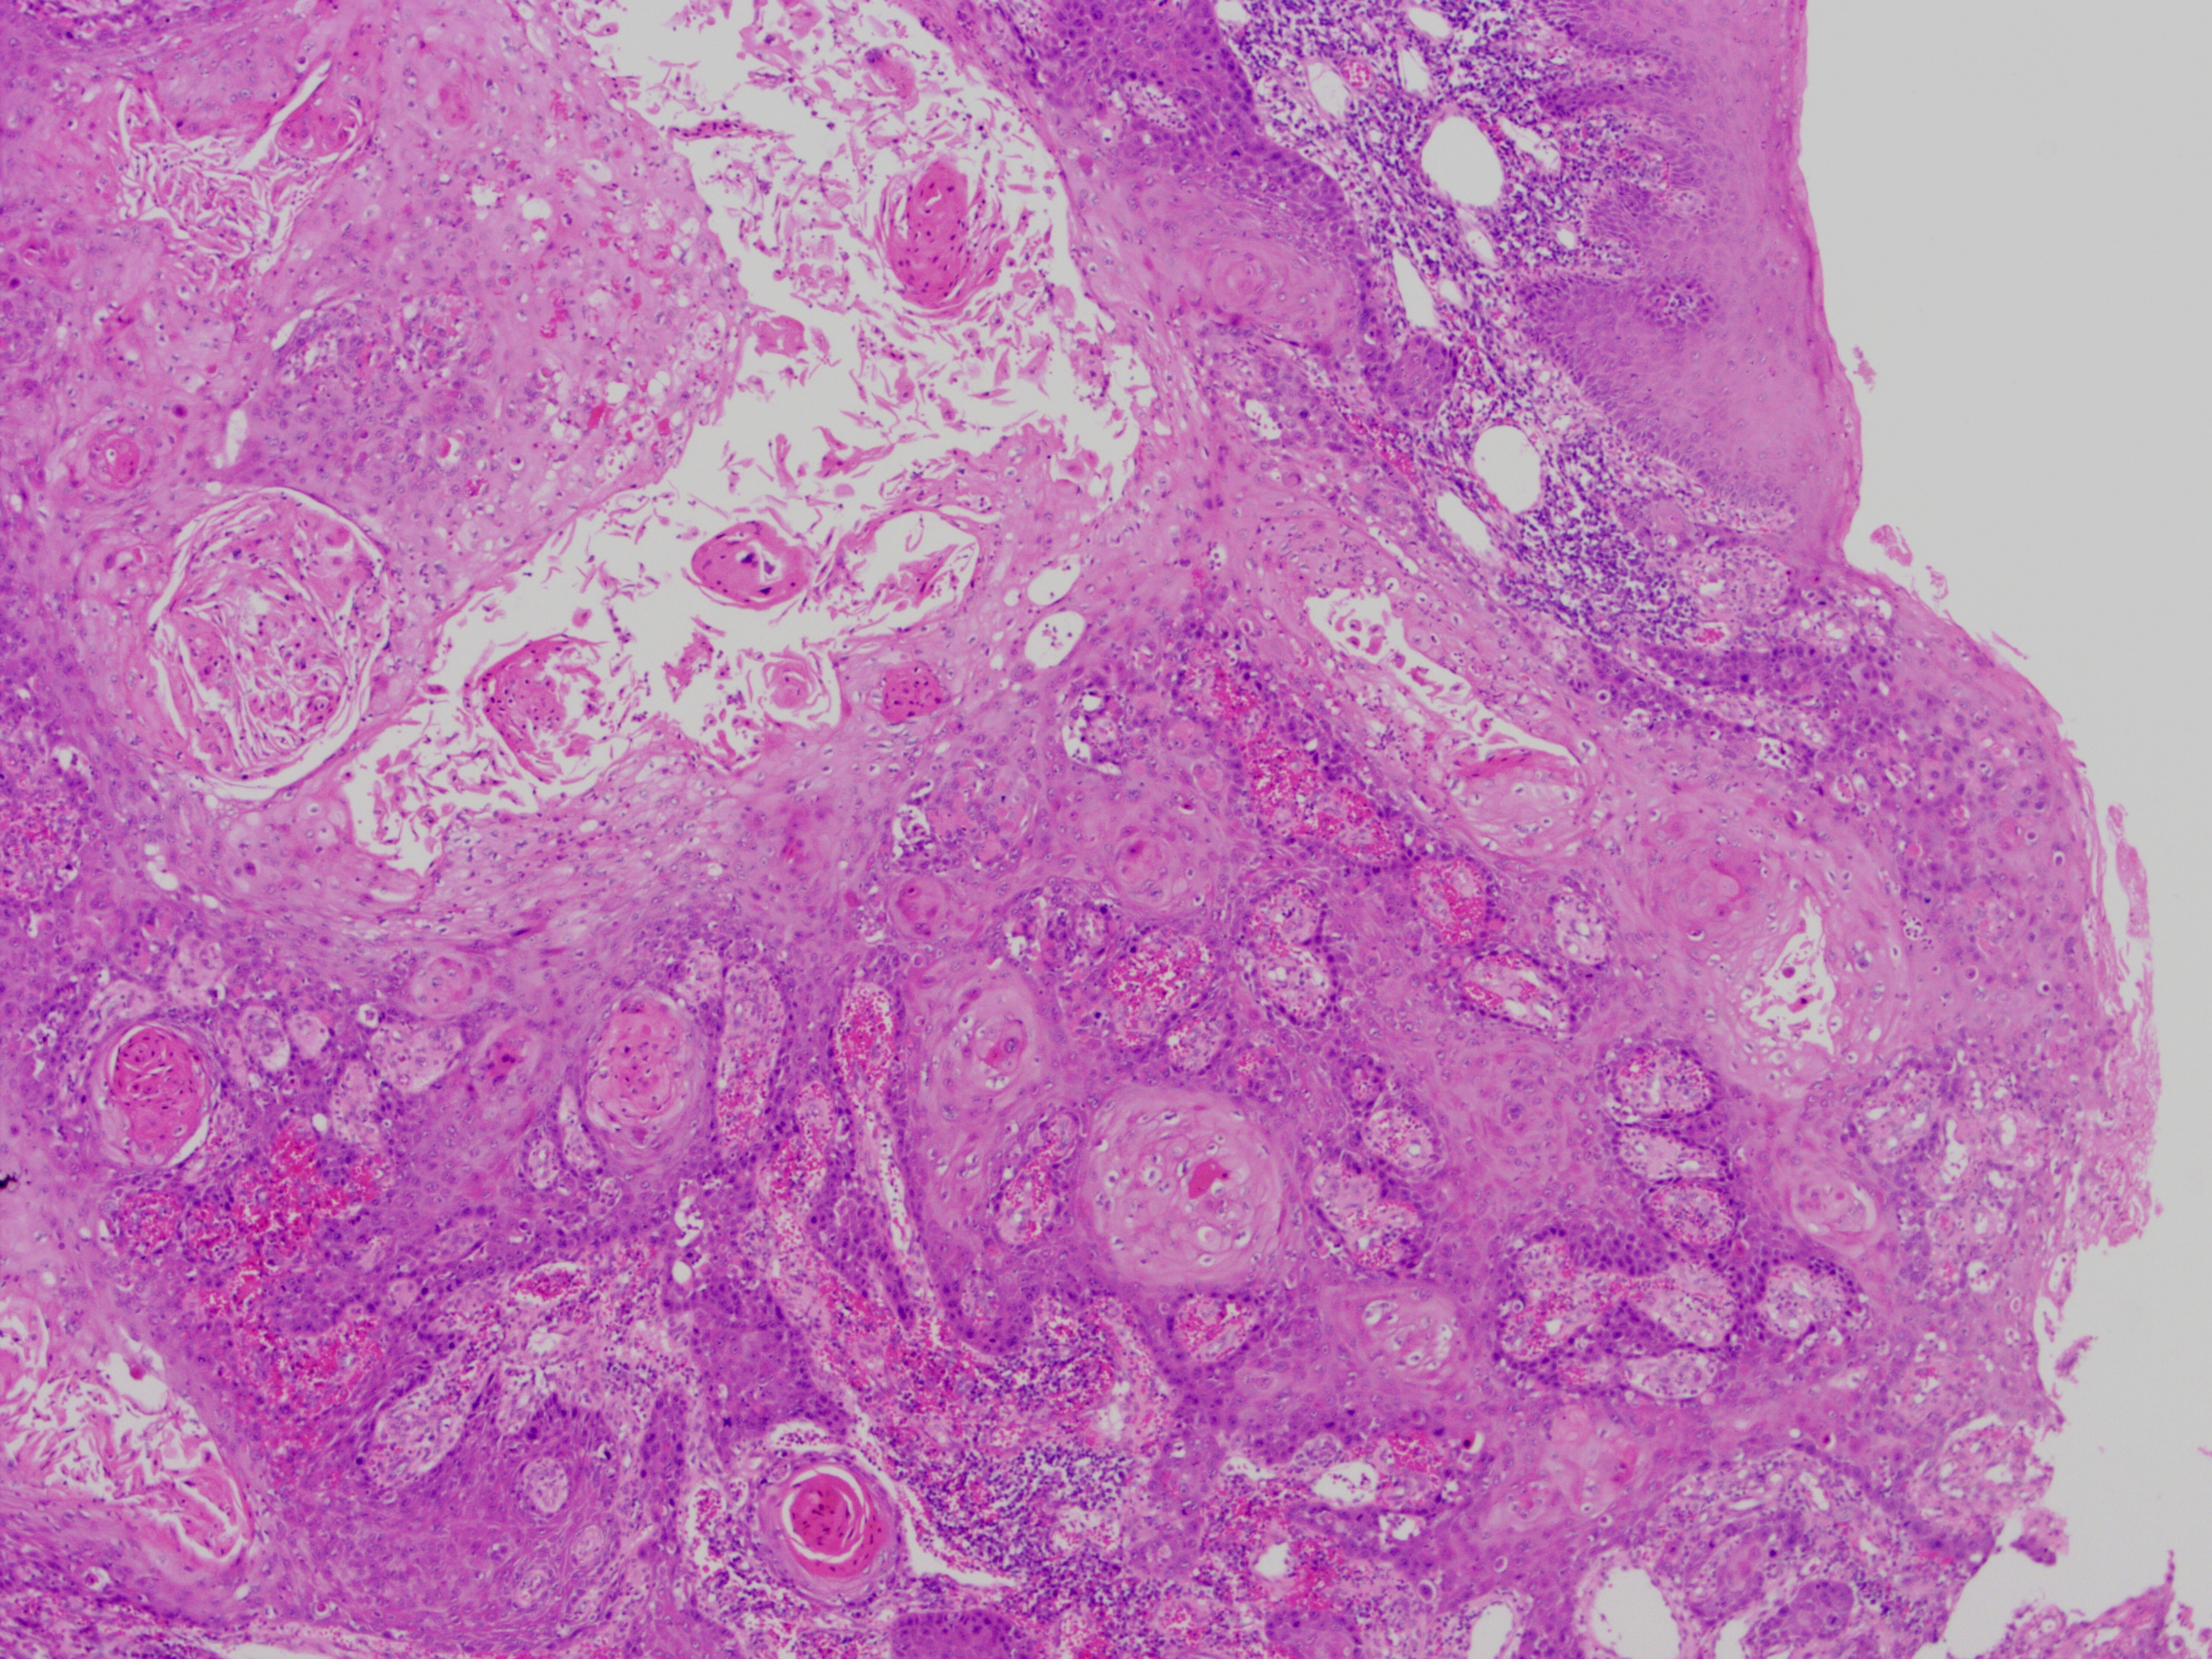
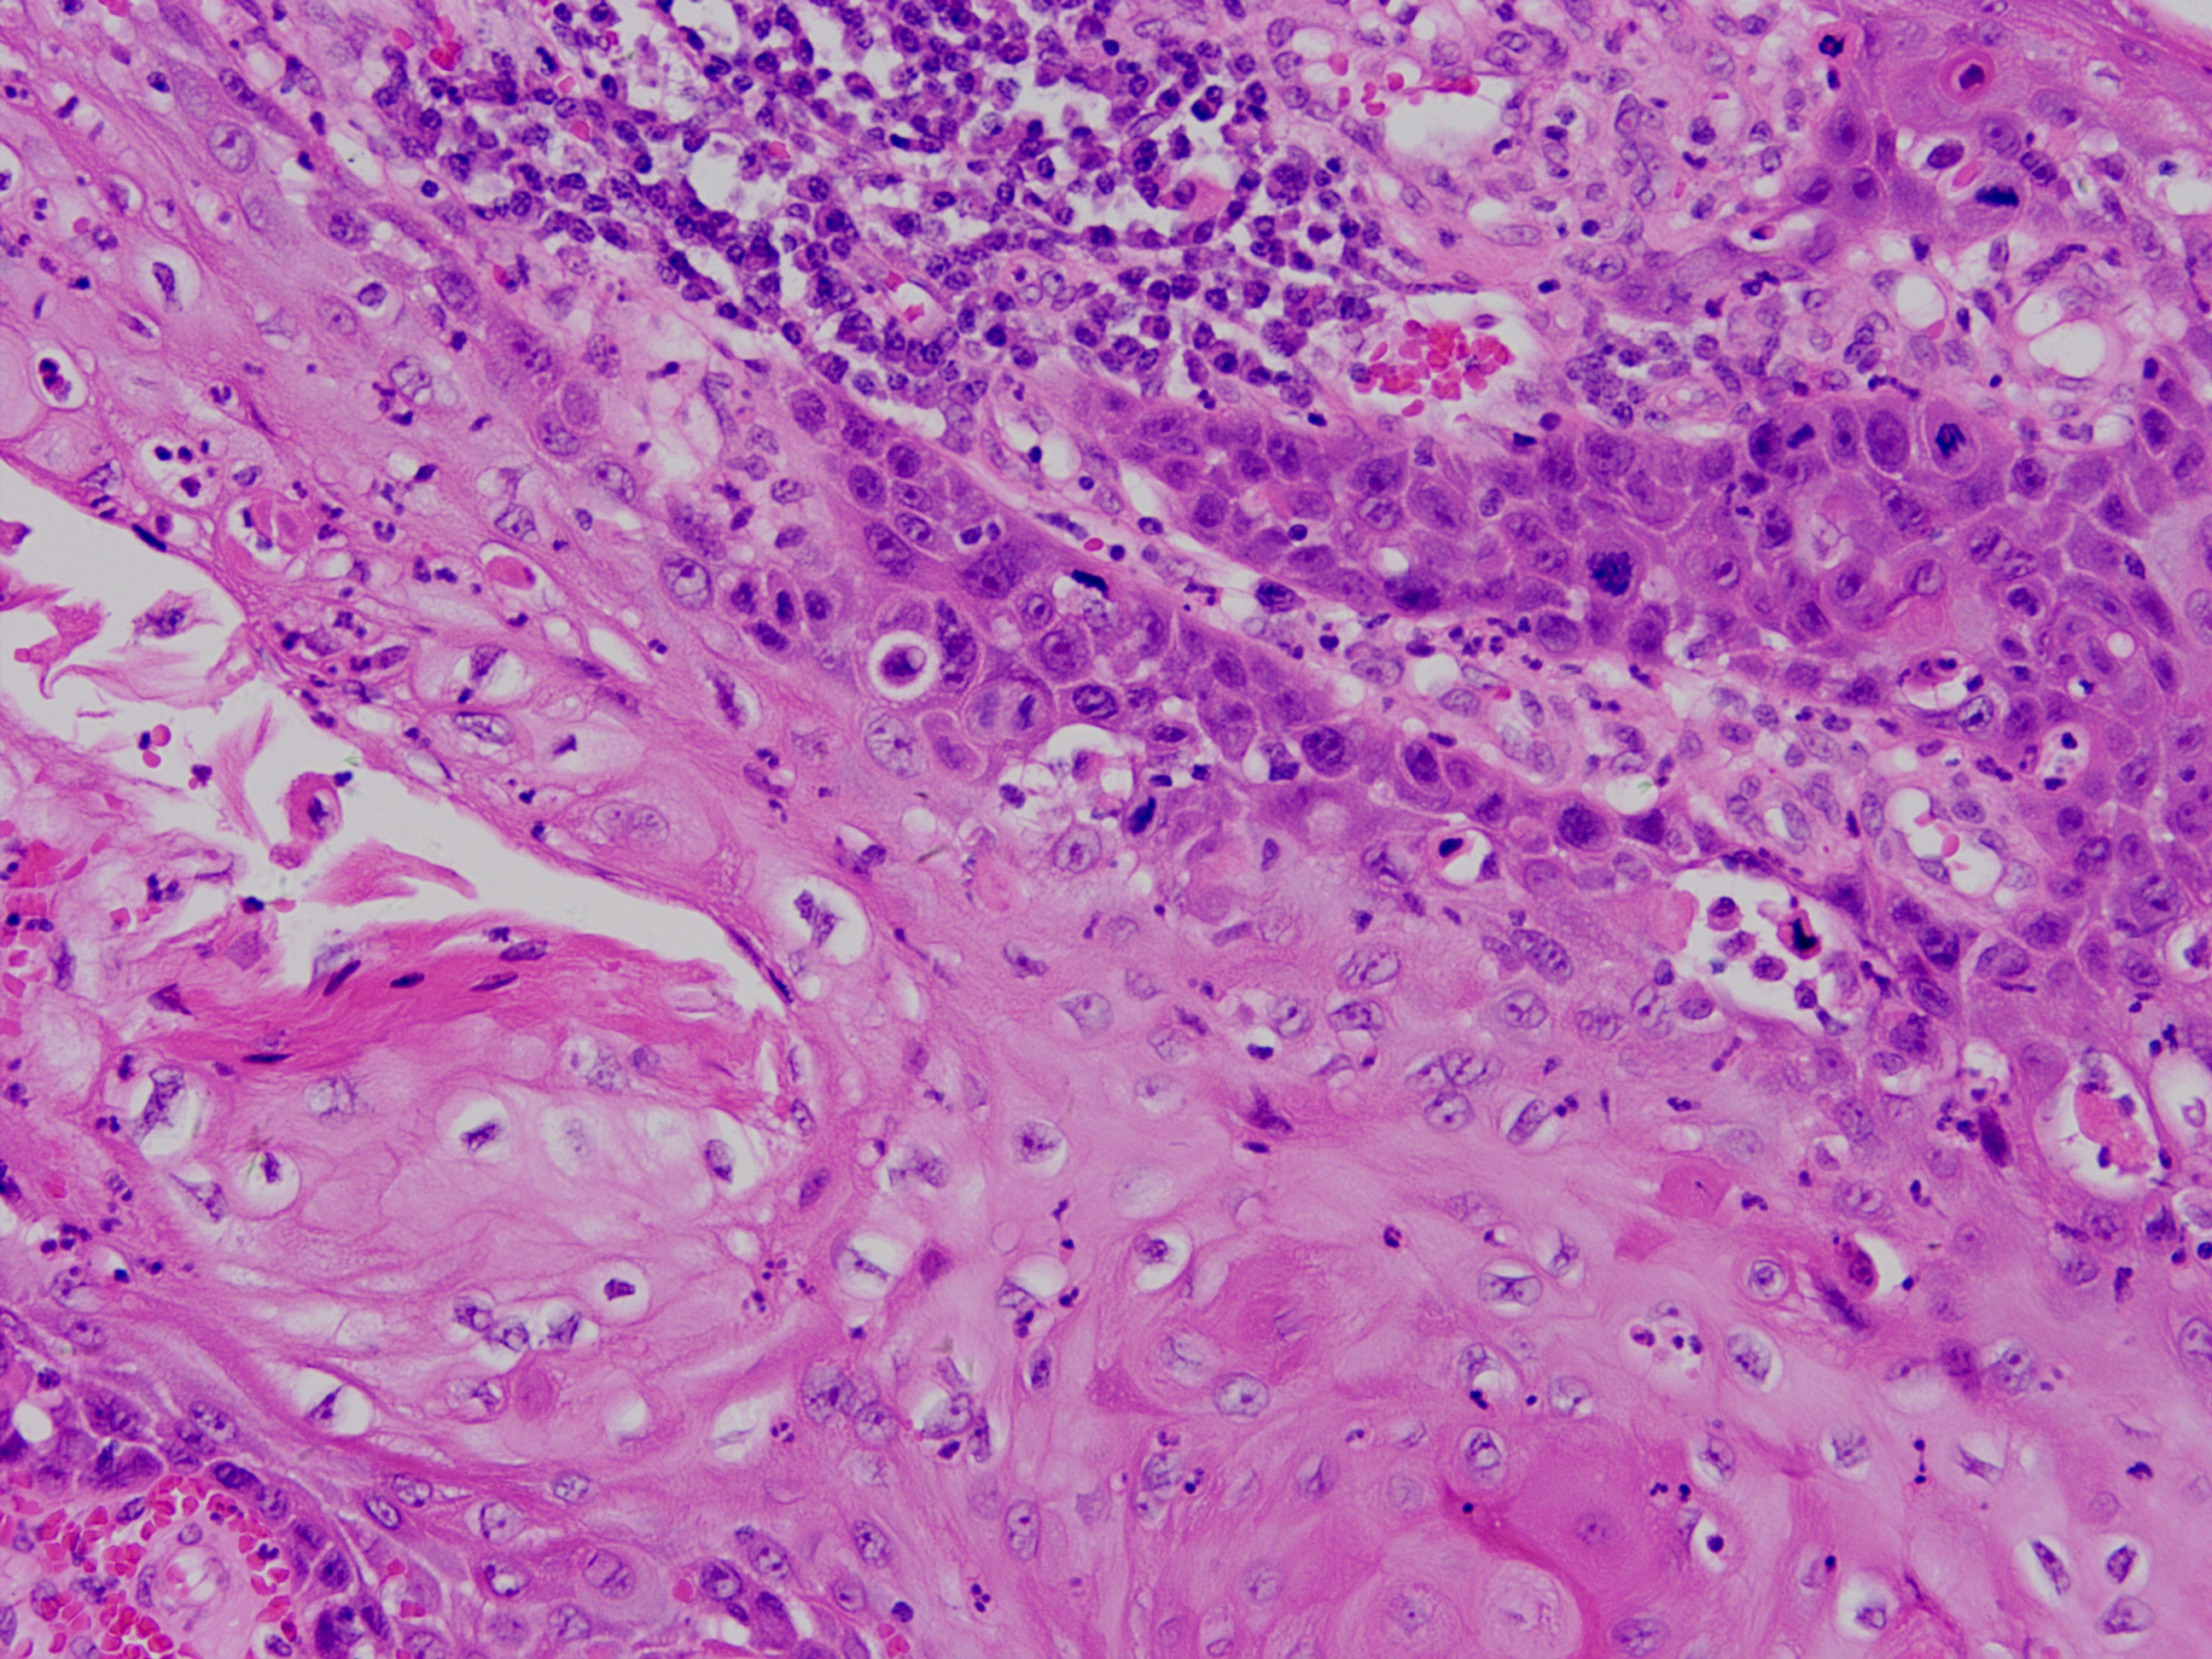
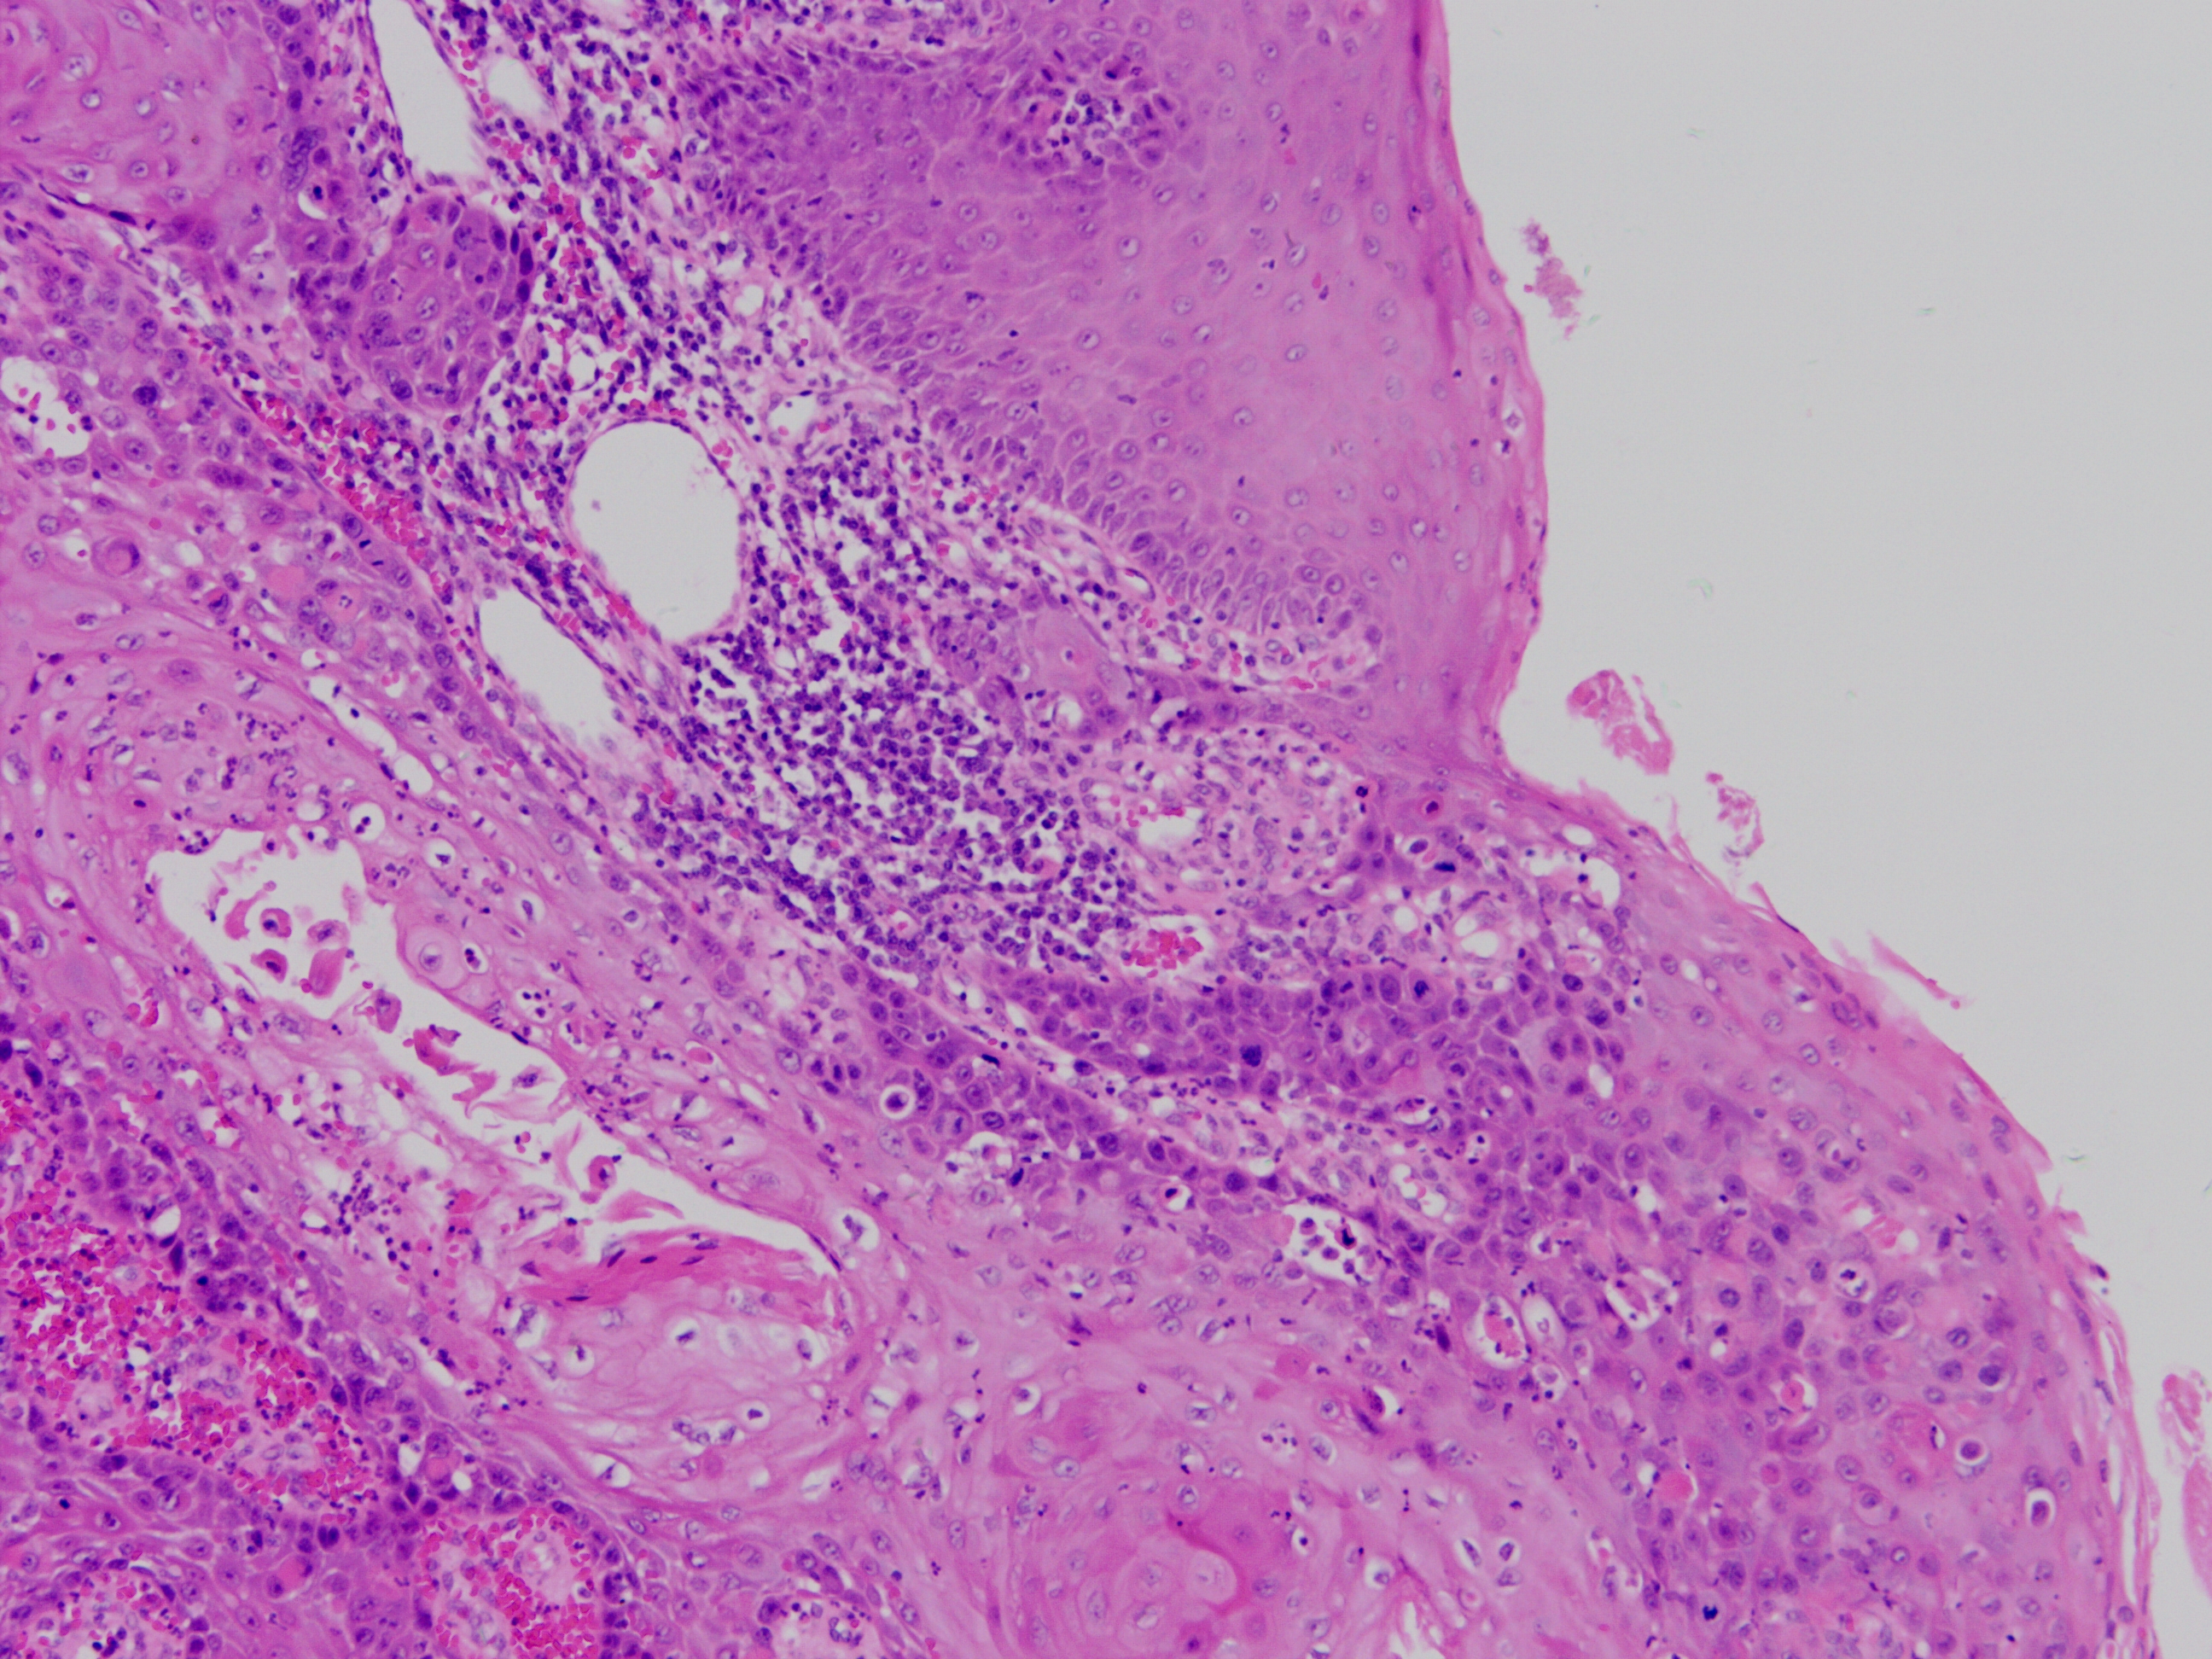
Three microscope photos: a lesion removed from the gingiva or jaw, stained with H&E, showing the lesion.
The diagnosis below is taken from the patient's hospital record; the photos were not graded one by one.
The tumor was diagnosed as oral squamous cell carcinoma, well differentiated.